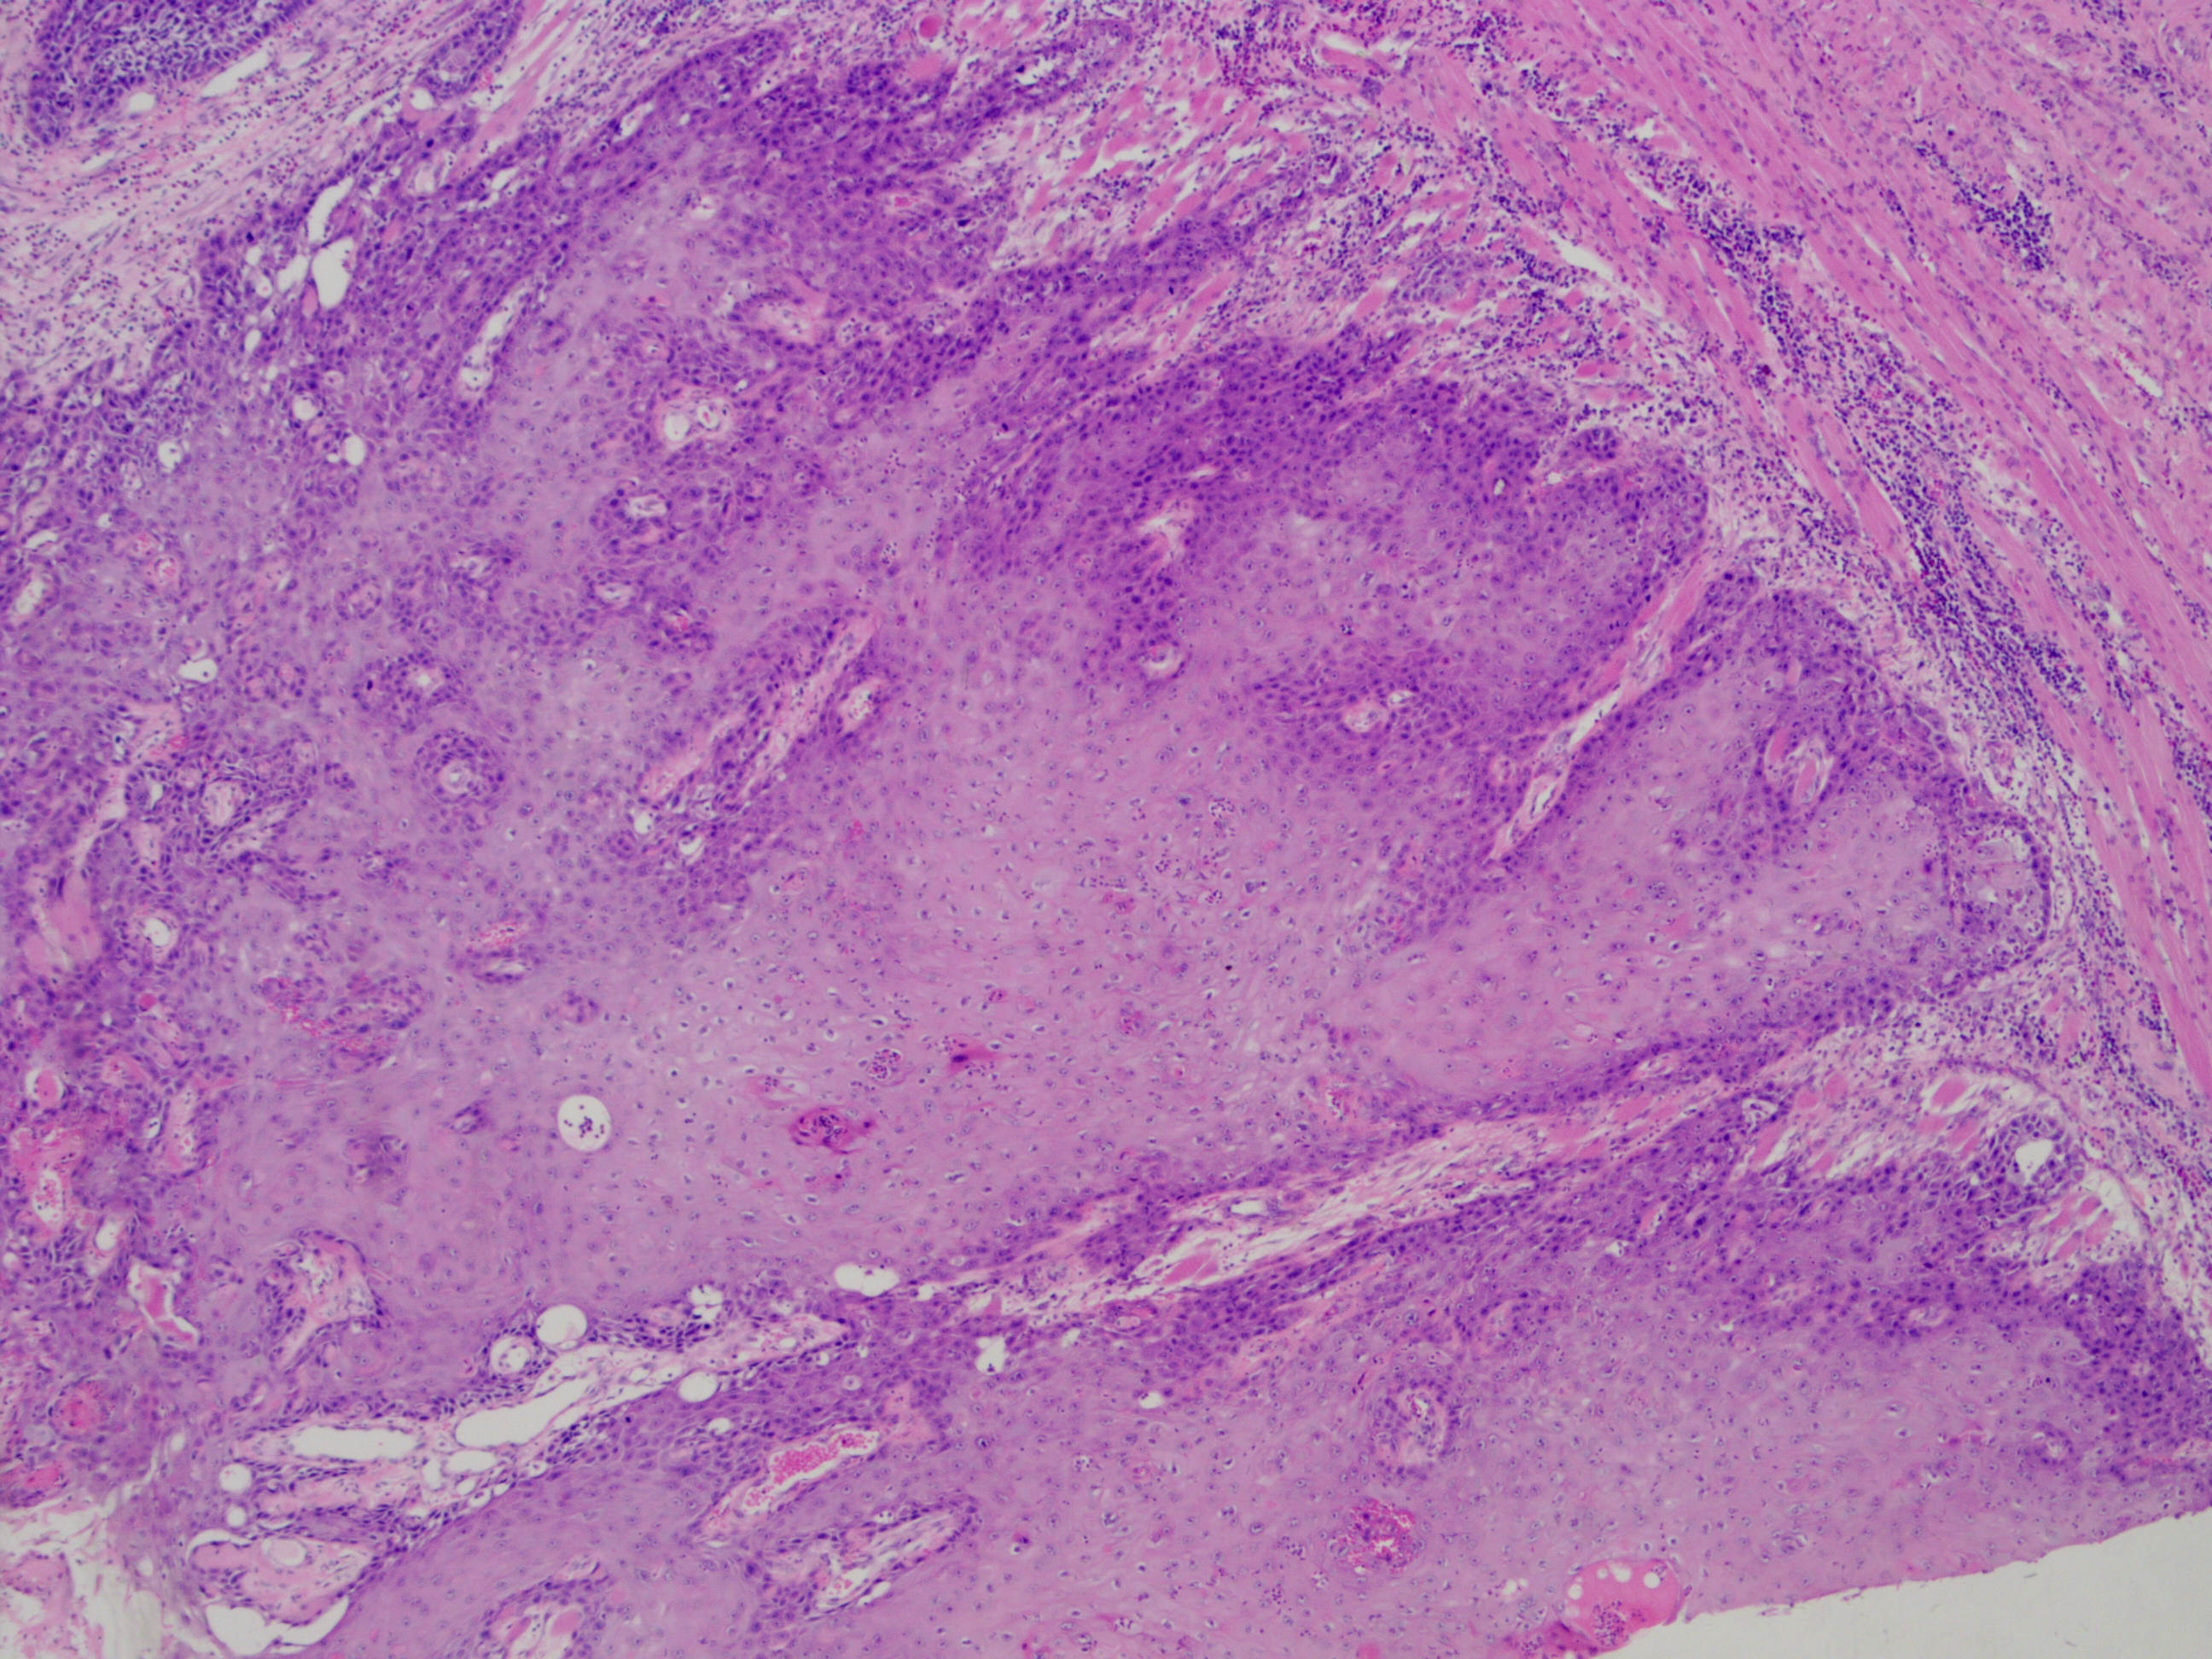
View 1: original magnification x40.
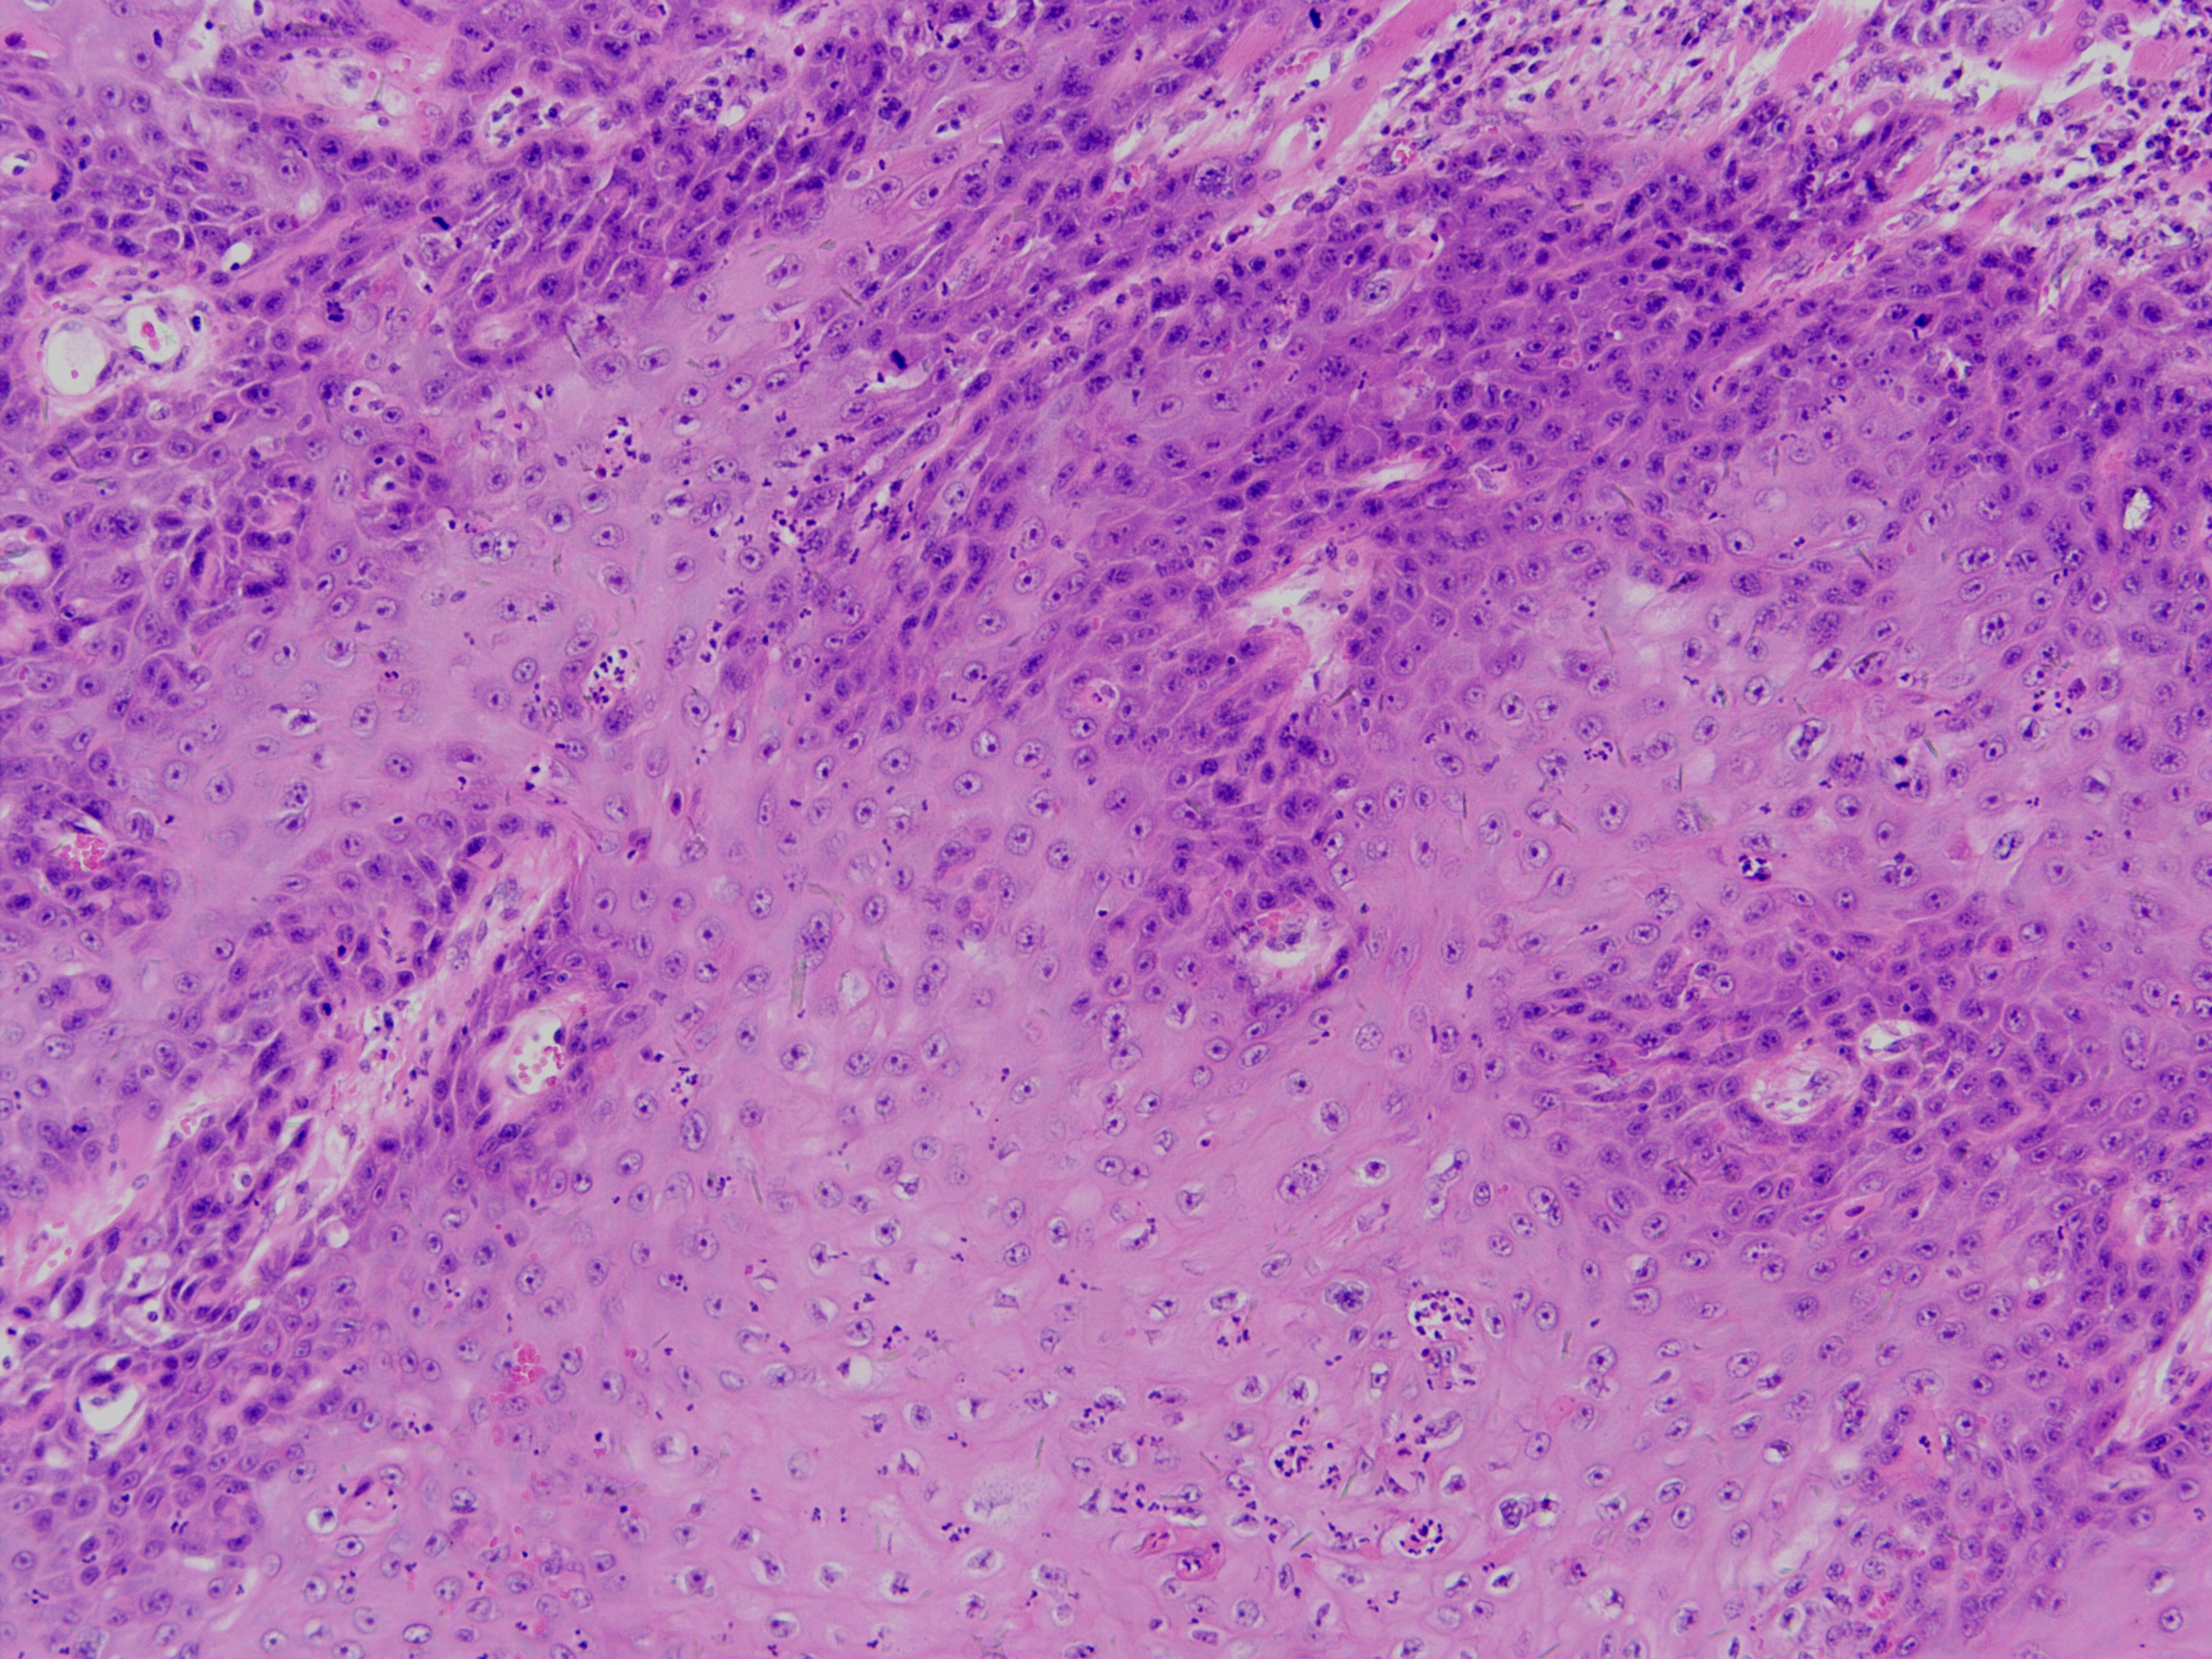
View 2: original magnification x100.
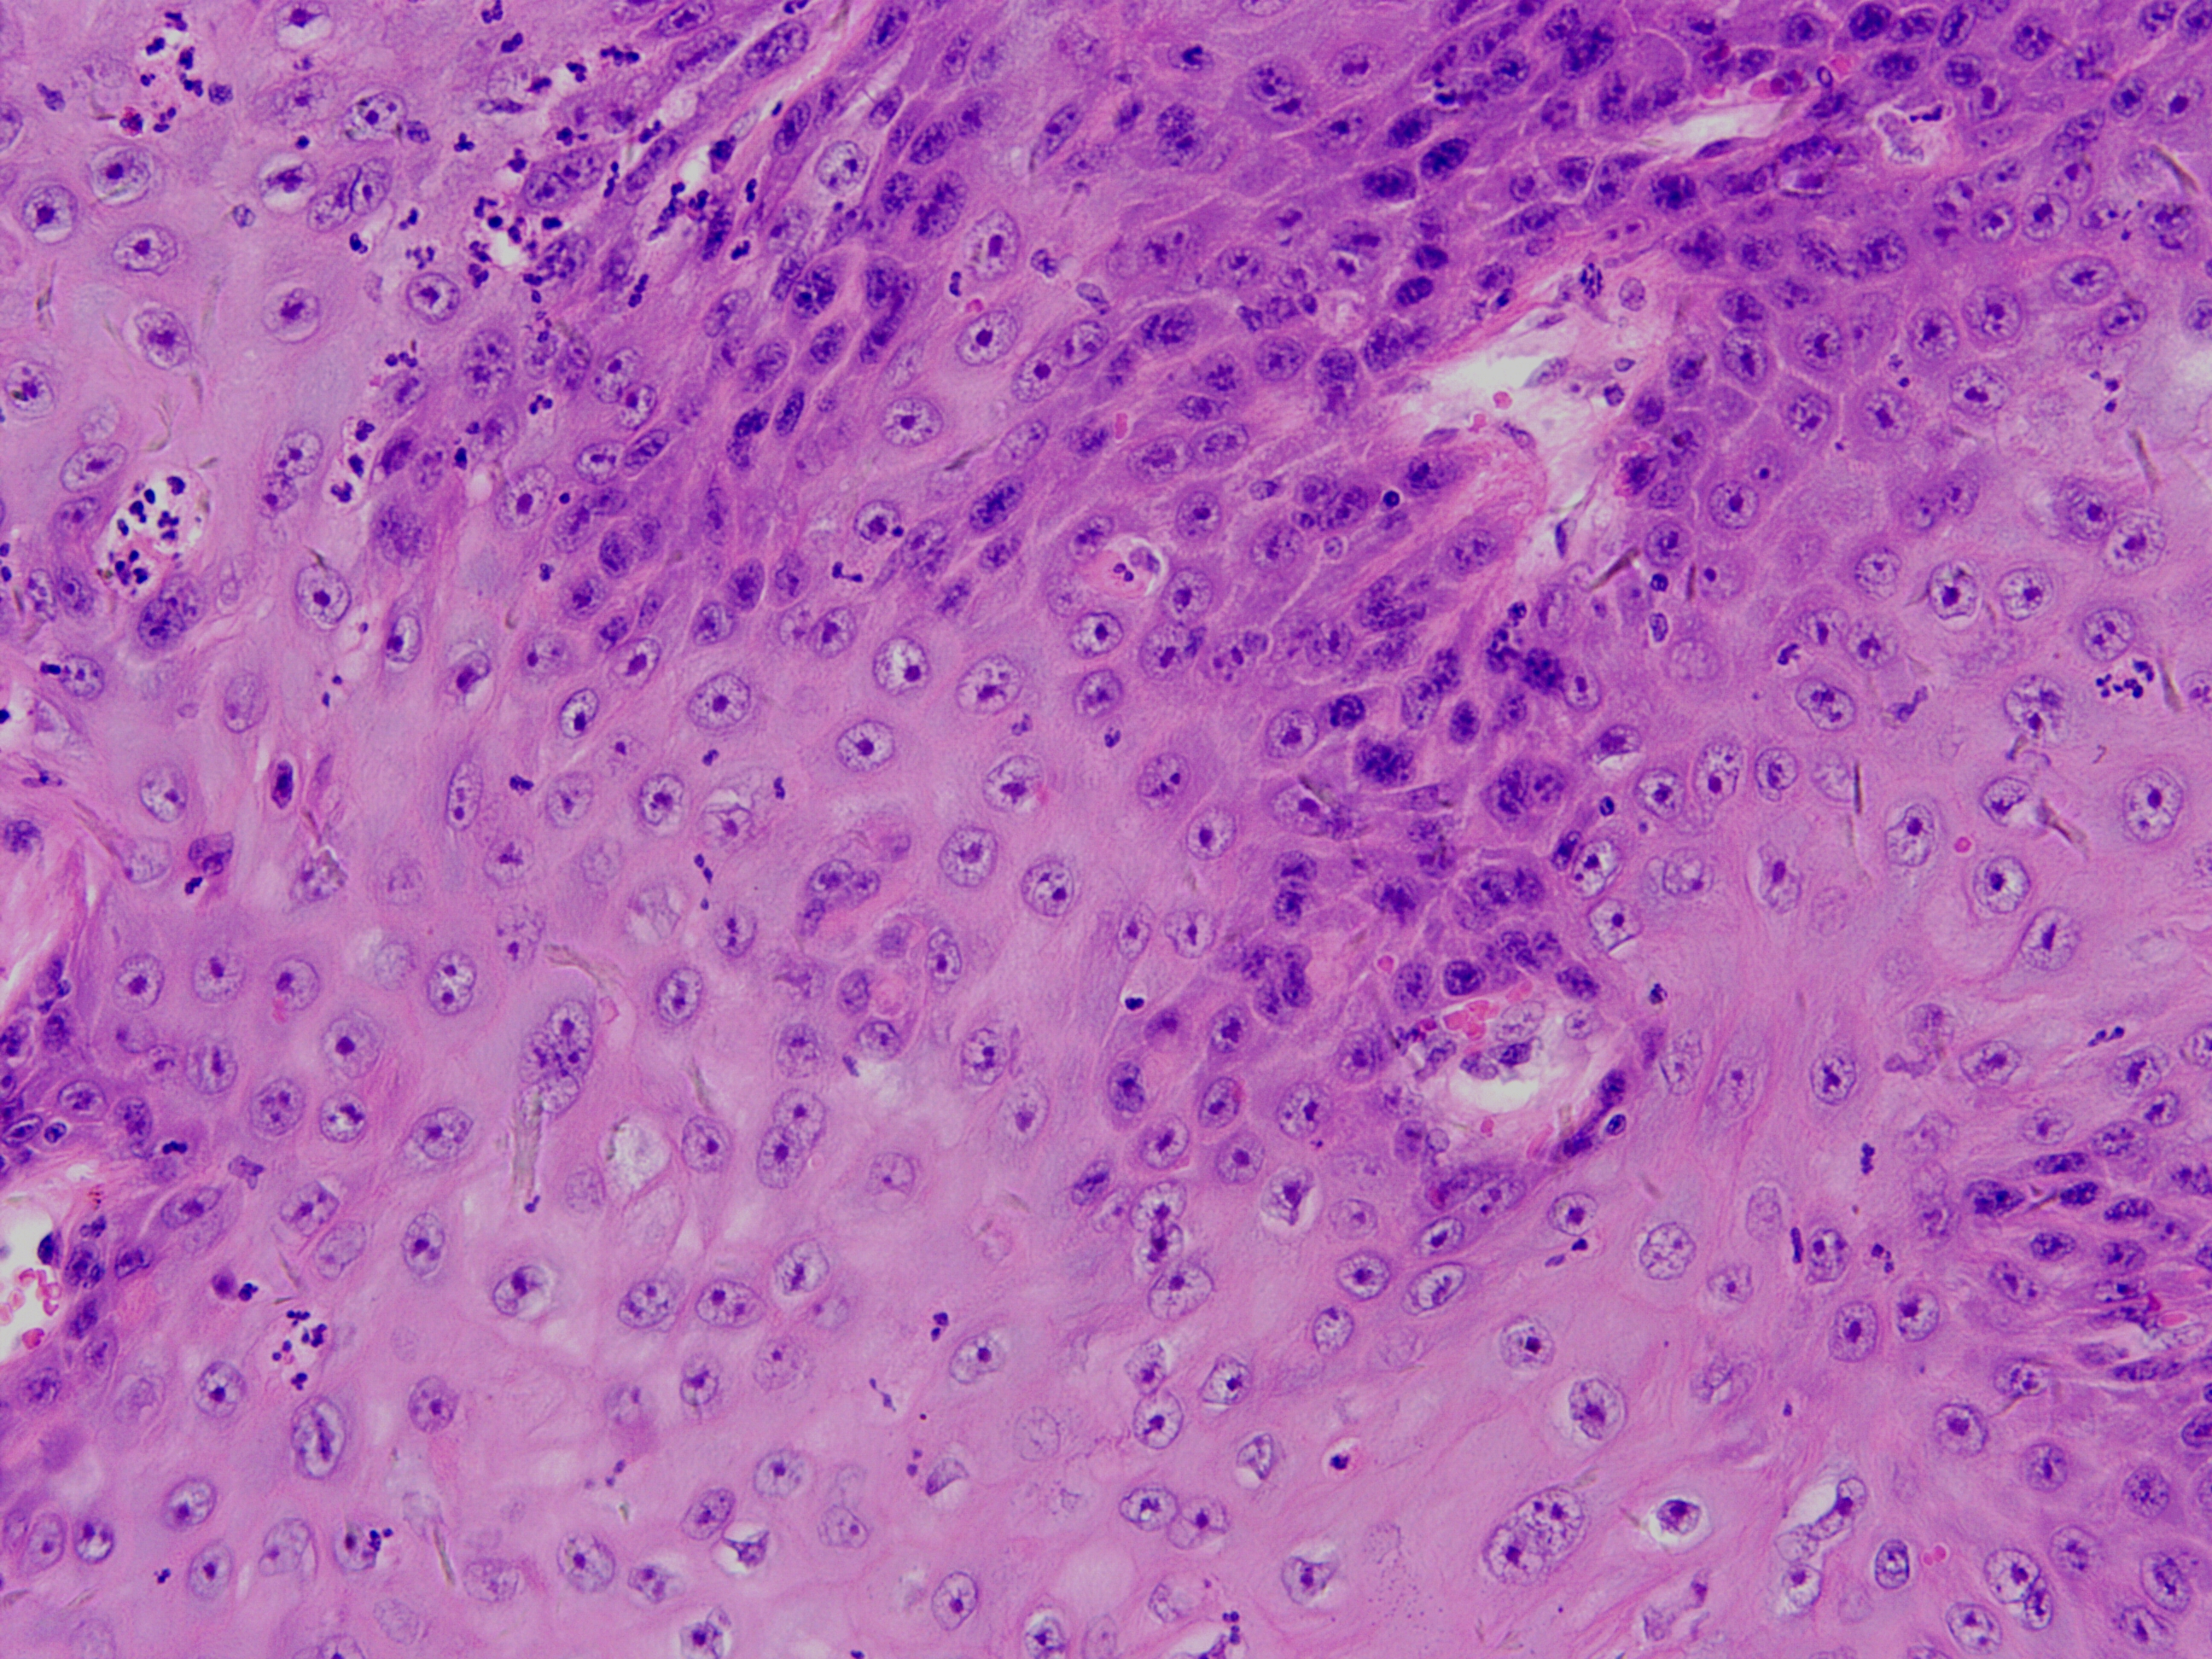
View 3: original magnification x200.
Formalin-fixed, paraffin-embedded tissue from the tongue, stained with H&E; three views of one area from the center of the lesion.
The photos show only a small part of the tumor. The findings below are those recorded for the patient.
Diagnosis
Well differentiated squamous cell carcinoma of the tongue.
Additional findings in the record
The record does not list vascular invasion, perineural invasion or regional lymph node metastasis. The record gives the resection margin as negative.